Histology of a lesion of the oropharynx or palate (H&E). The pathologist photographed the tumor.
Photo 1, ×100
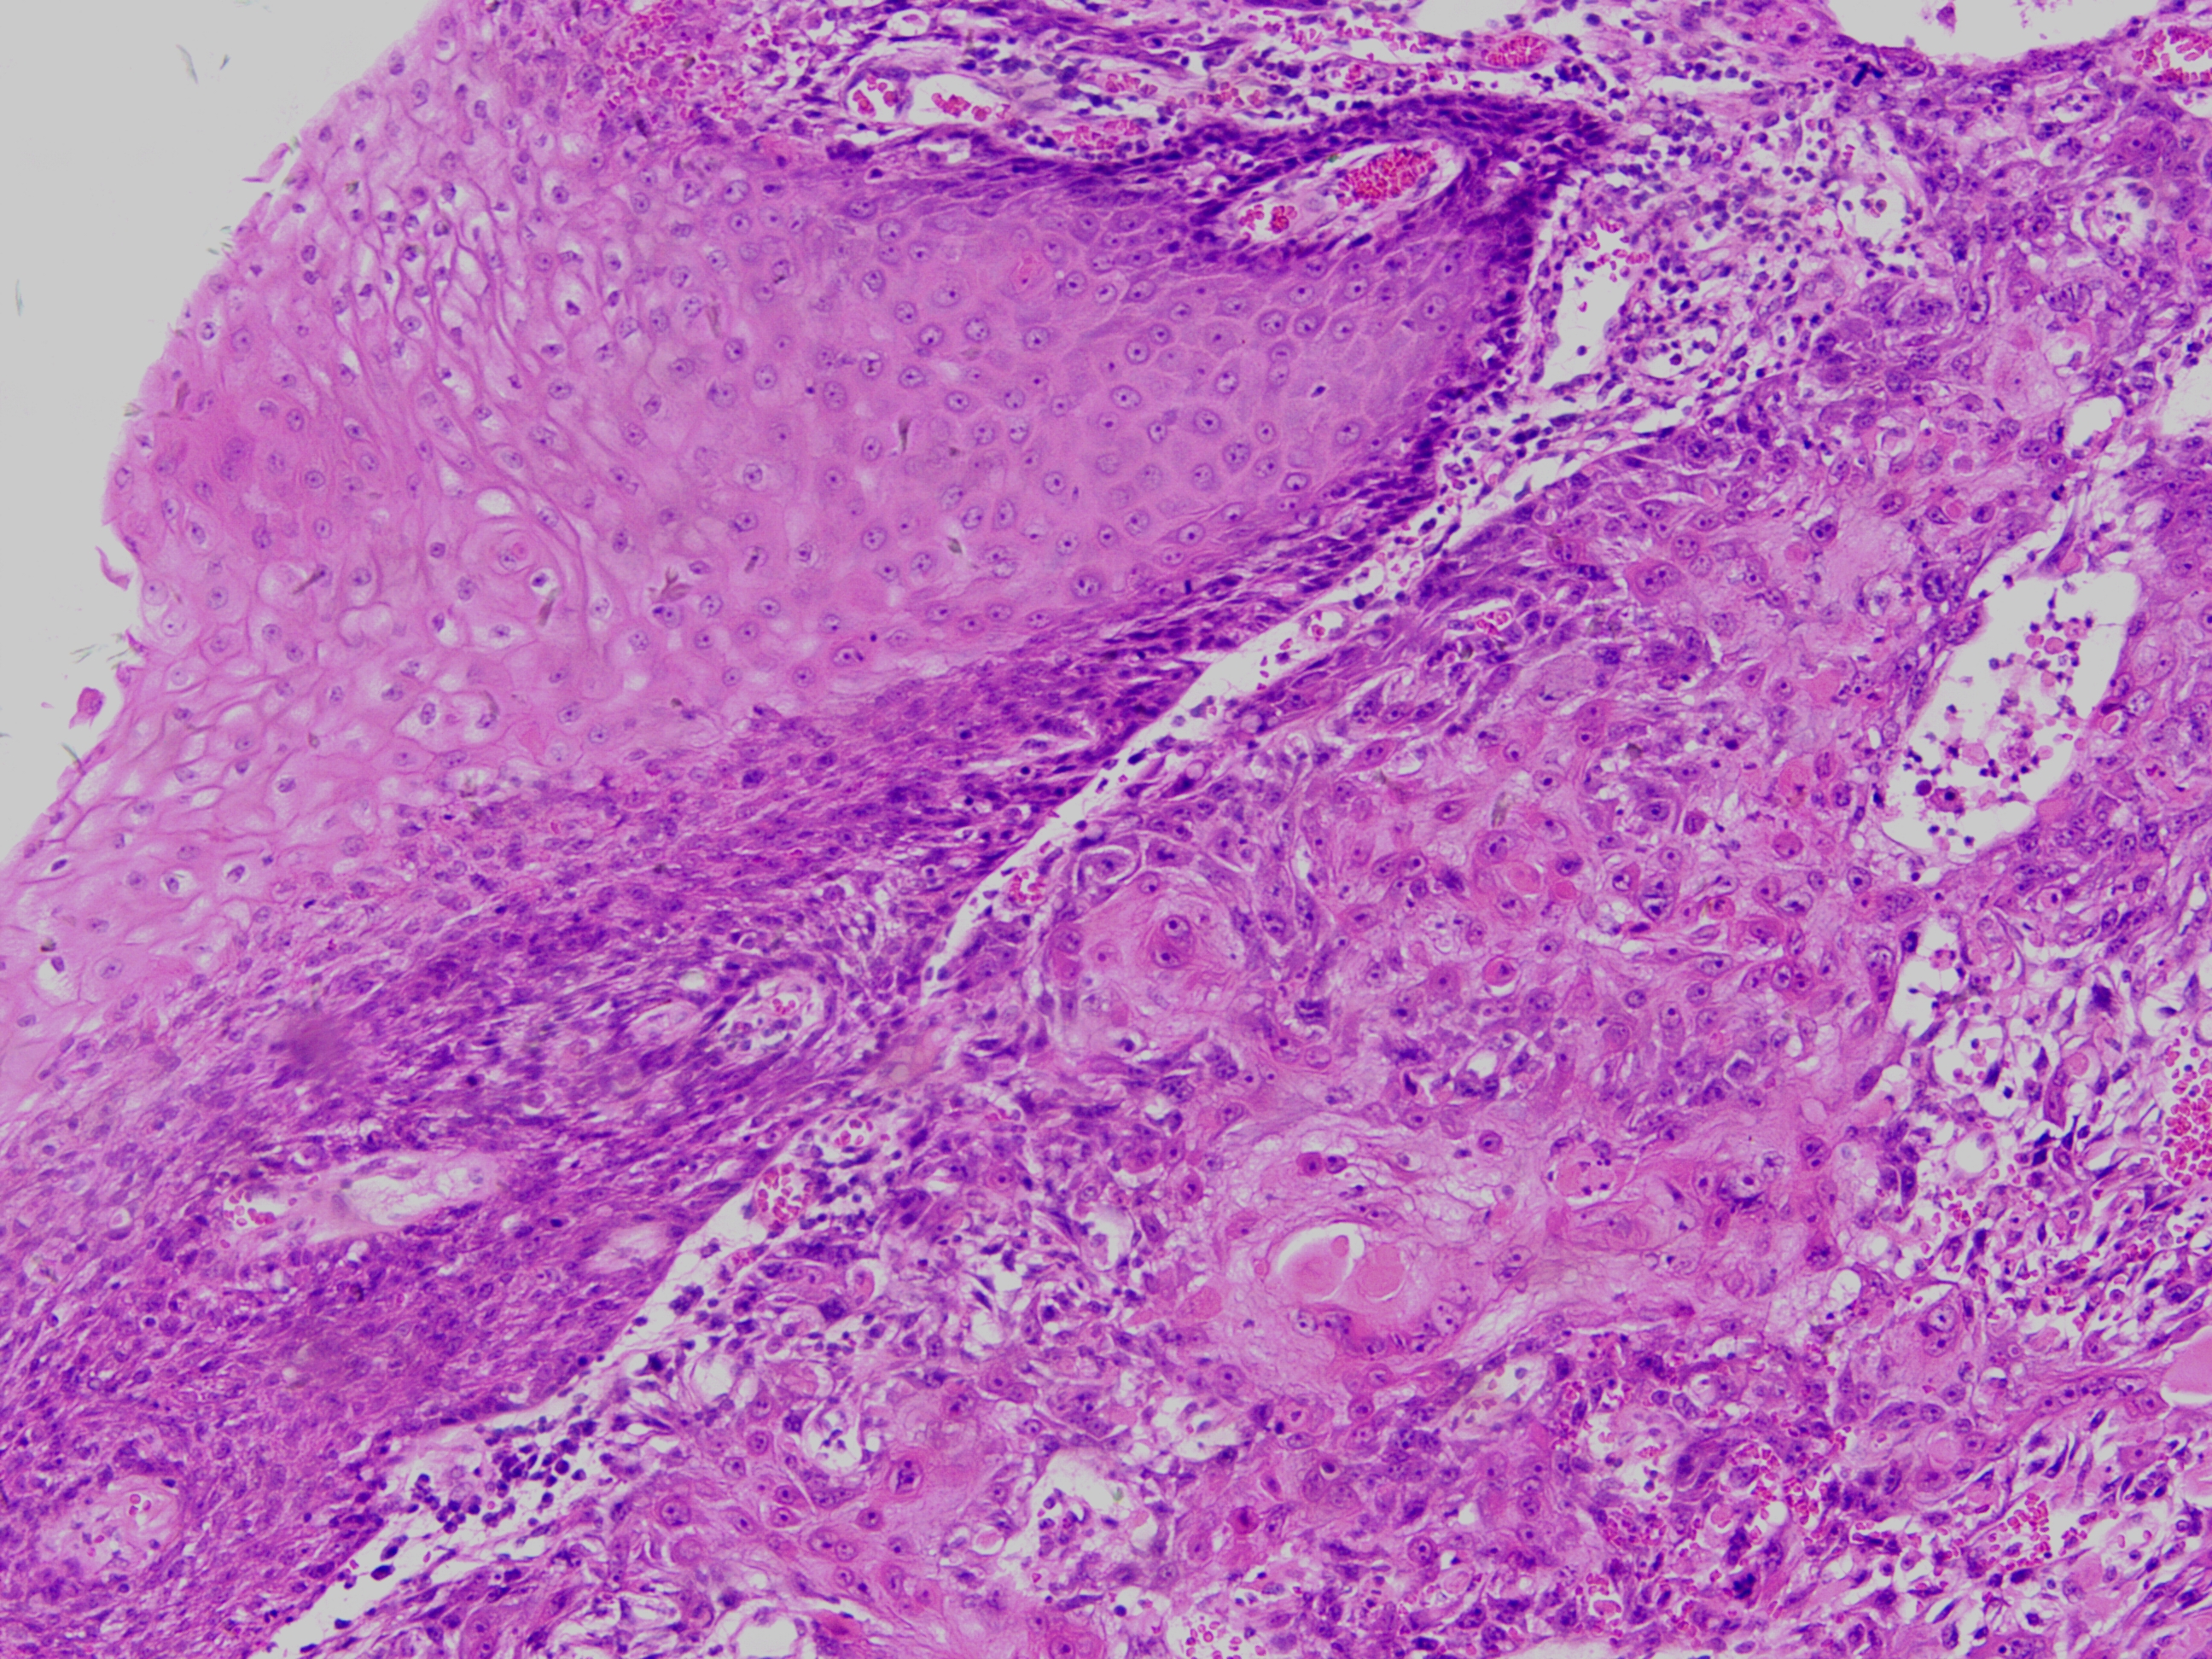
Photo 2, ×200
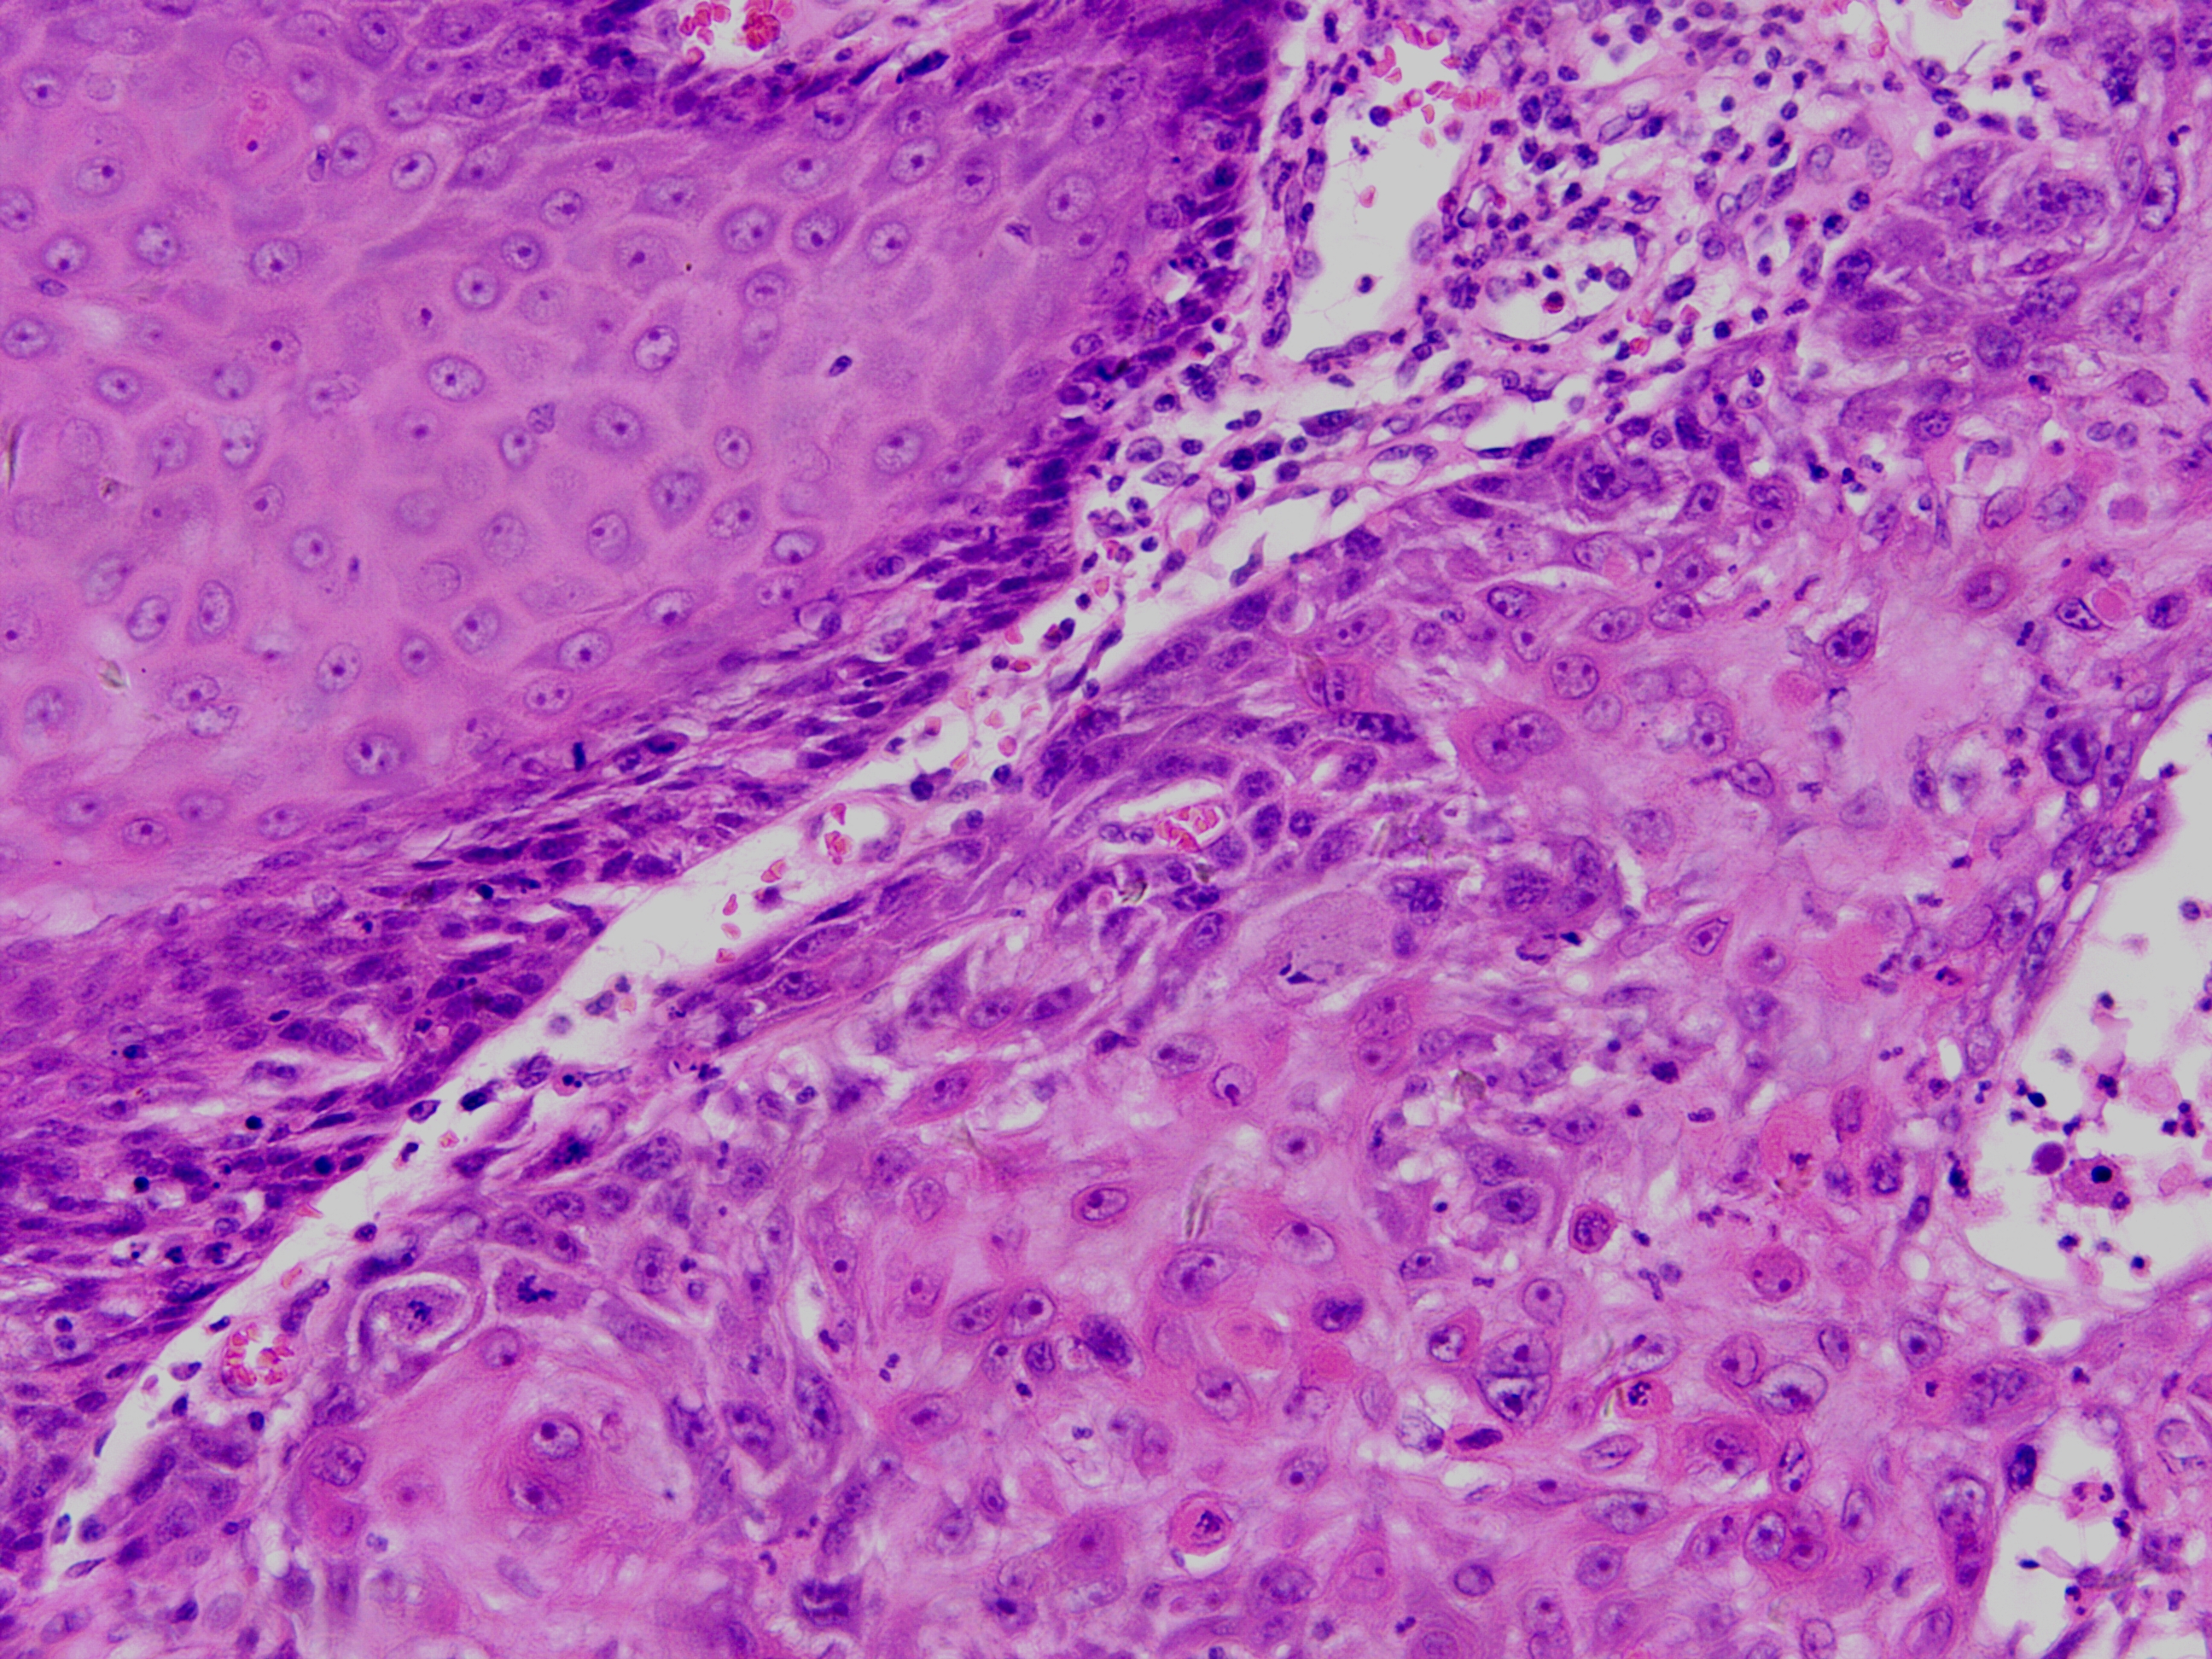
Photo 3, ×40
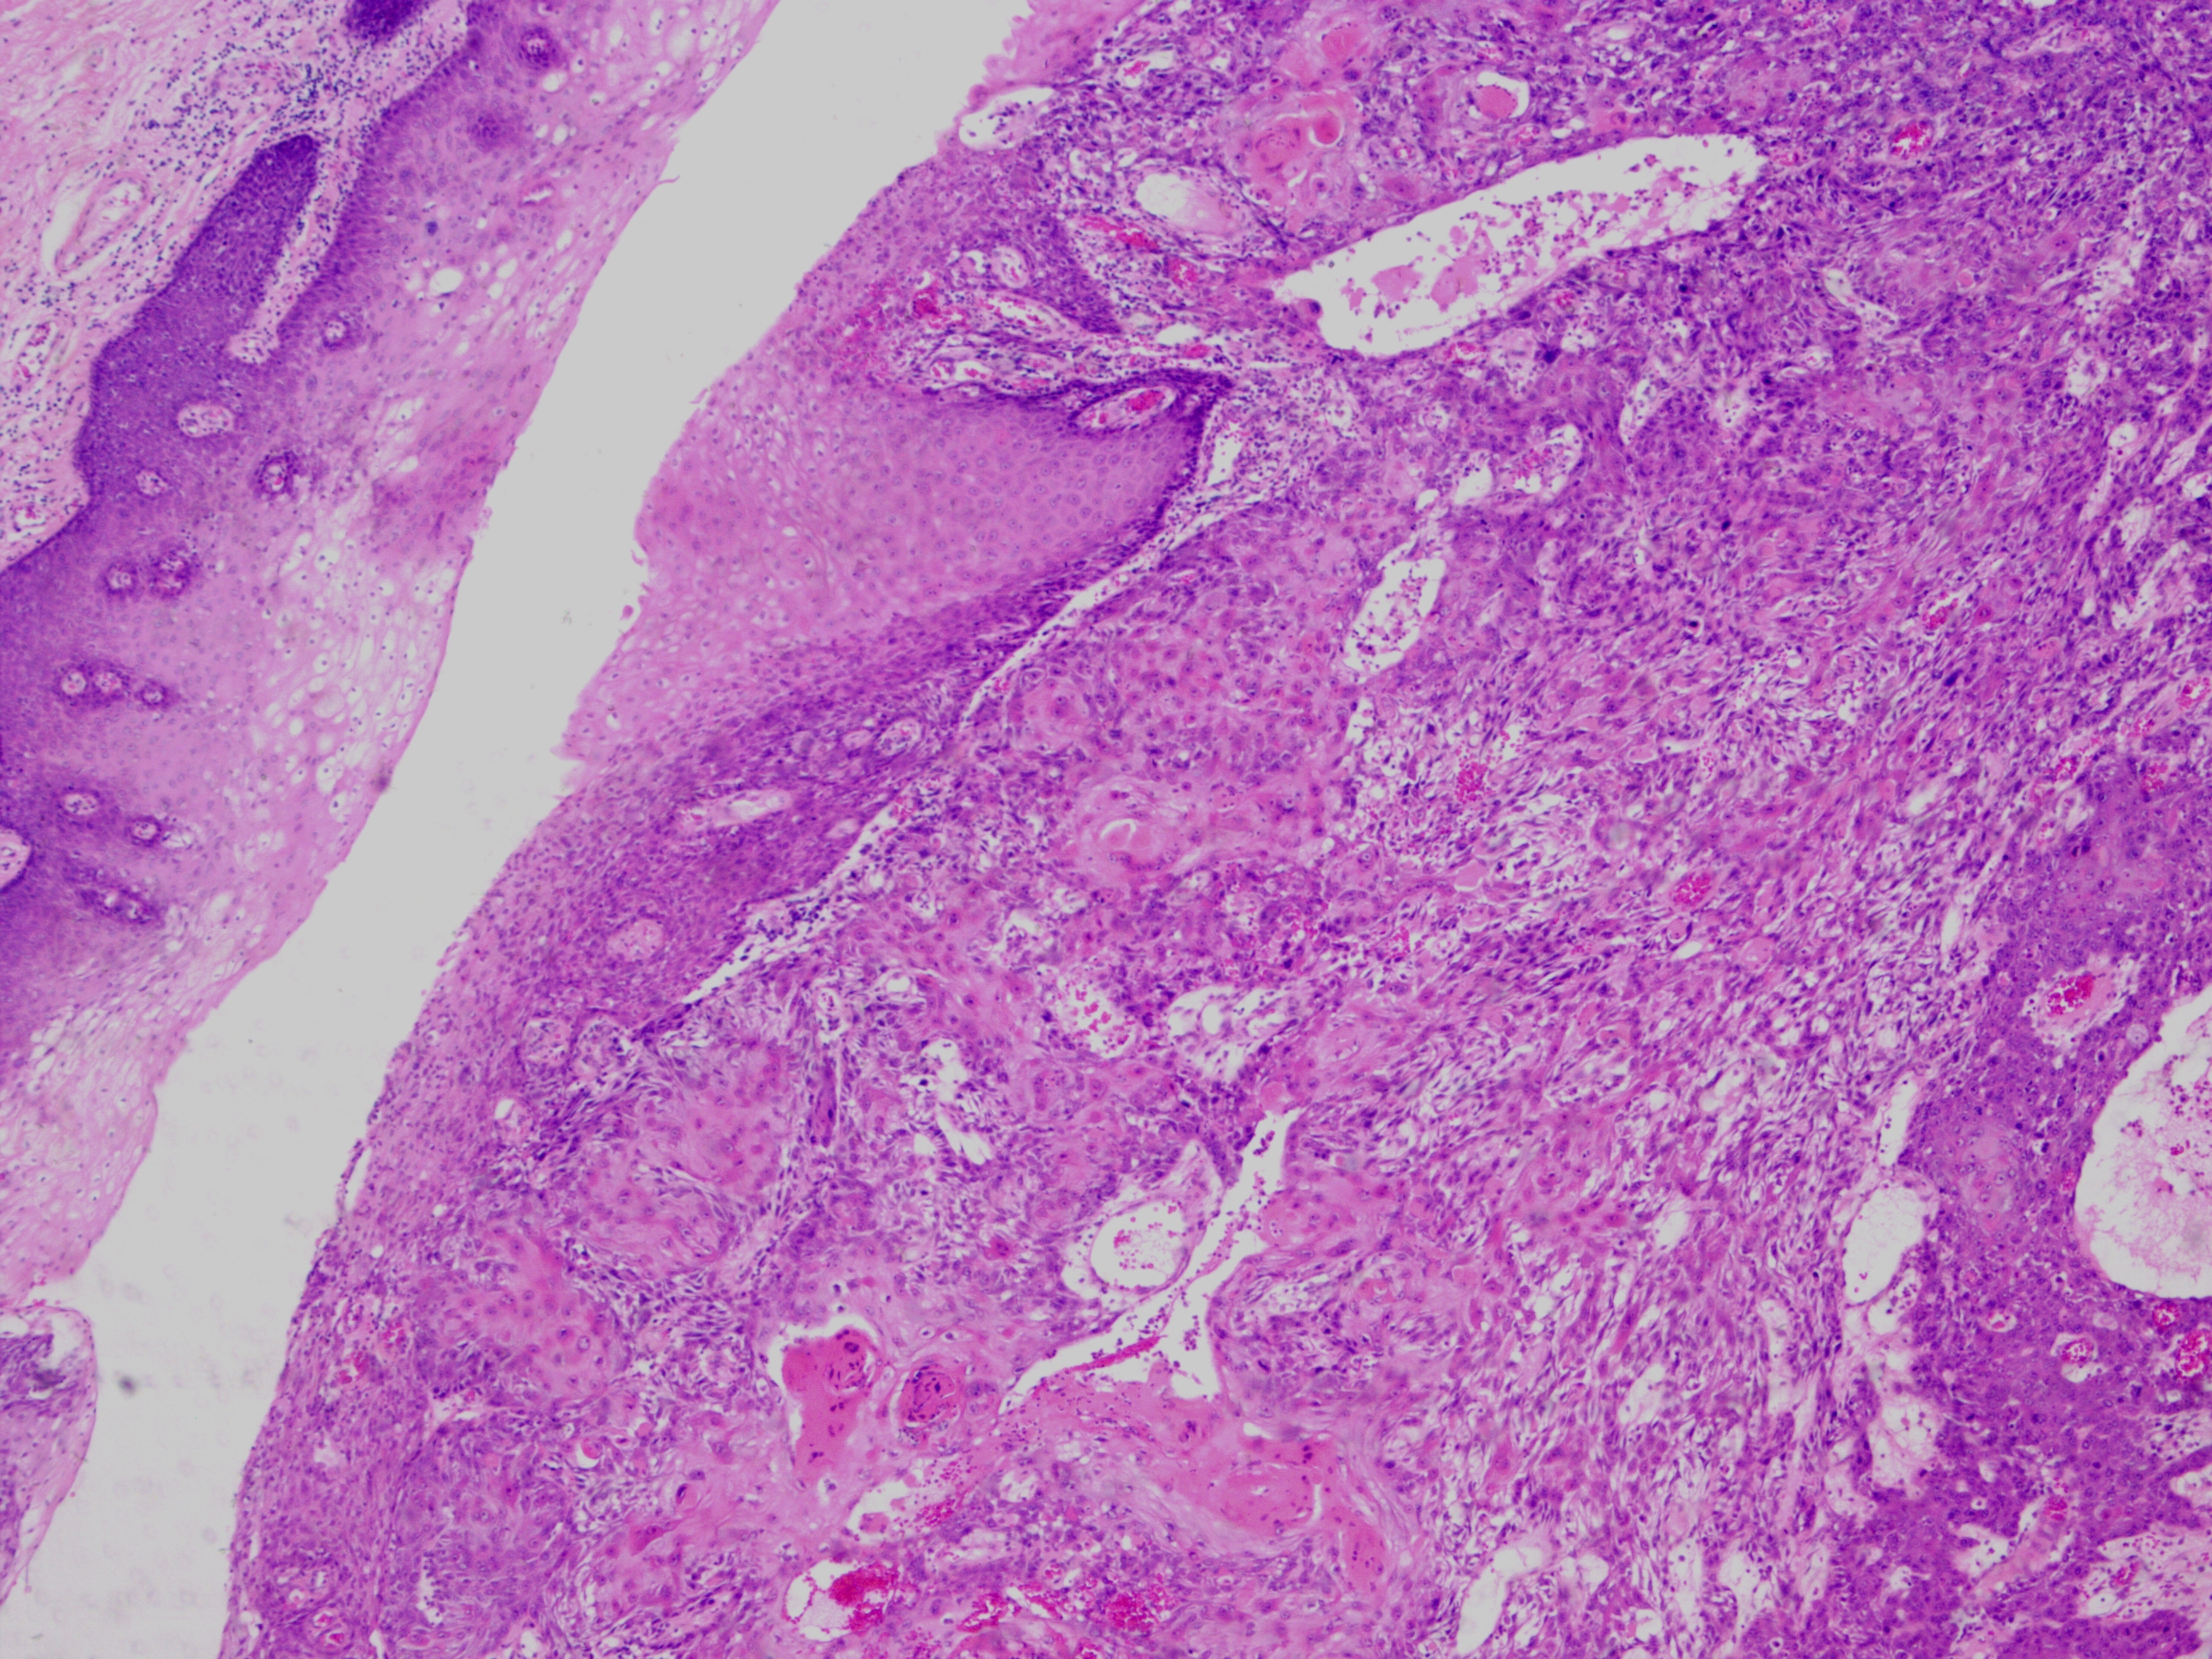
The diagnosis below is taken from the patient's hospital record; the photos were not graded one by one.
Pathology gave a diagnosis of squamous cell carcinoma, moderately differentiated.